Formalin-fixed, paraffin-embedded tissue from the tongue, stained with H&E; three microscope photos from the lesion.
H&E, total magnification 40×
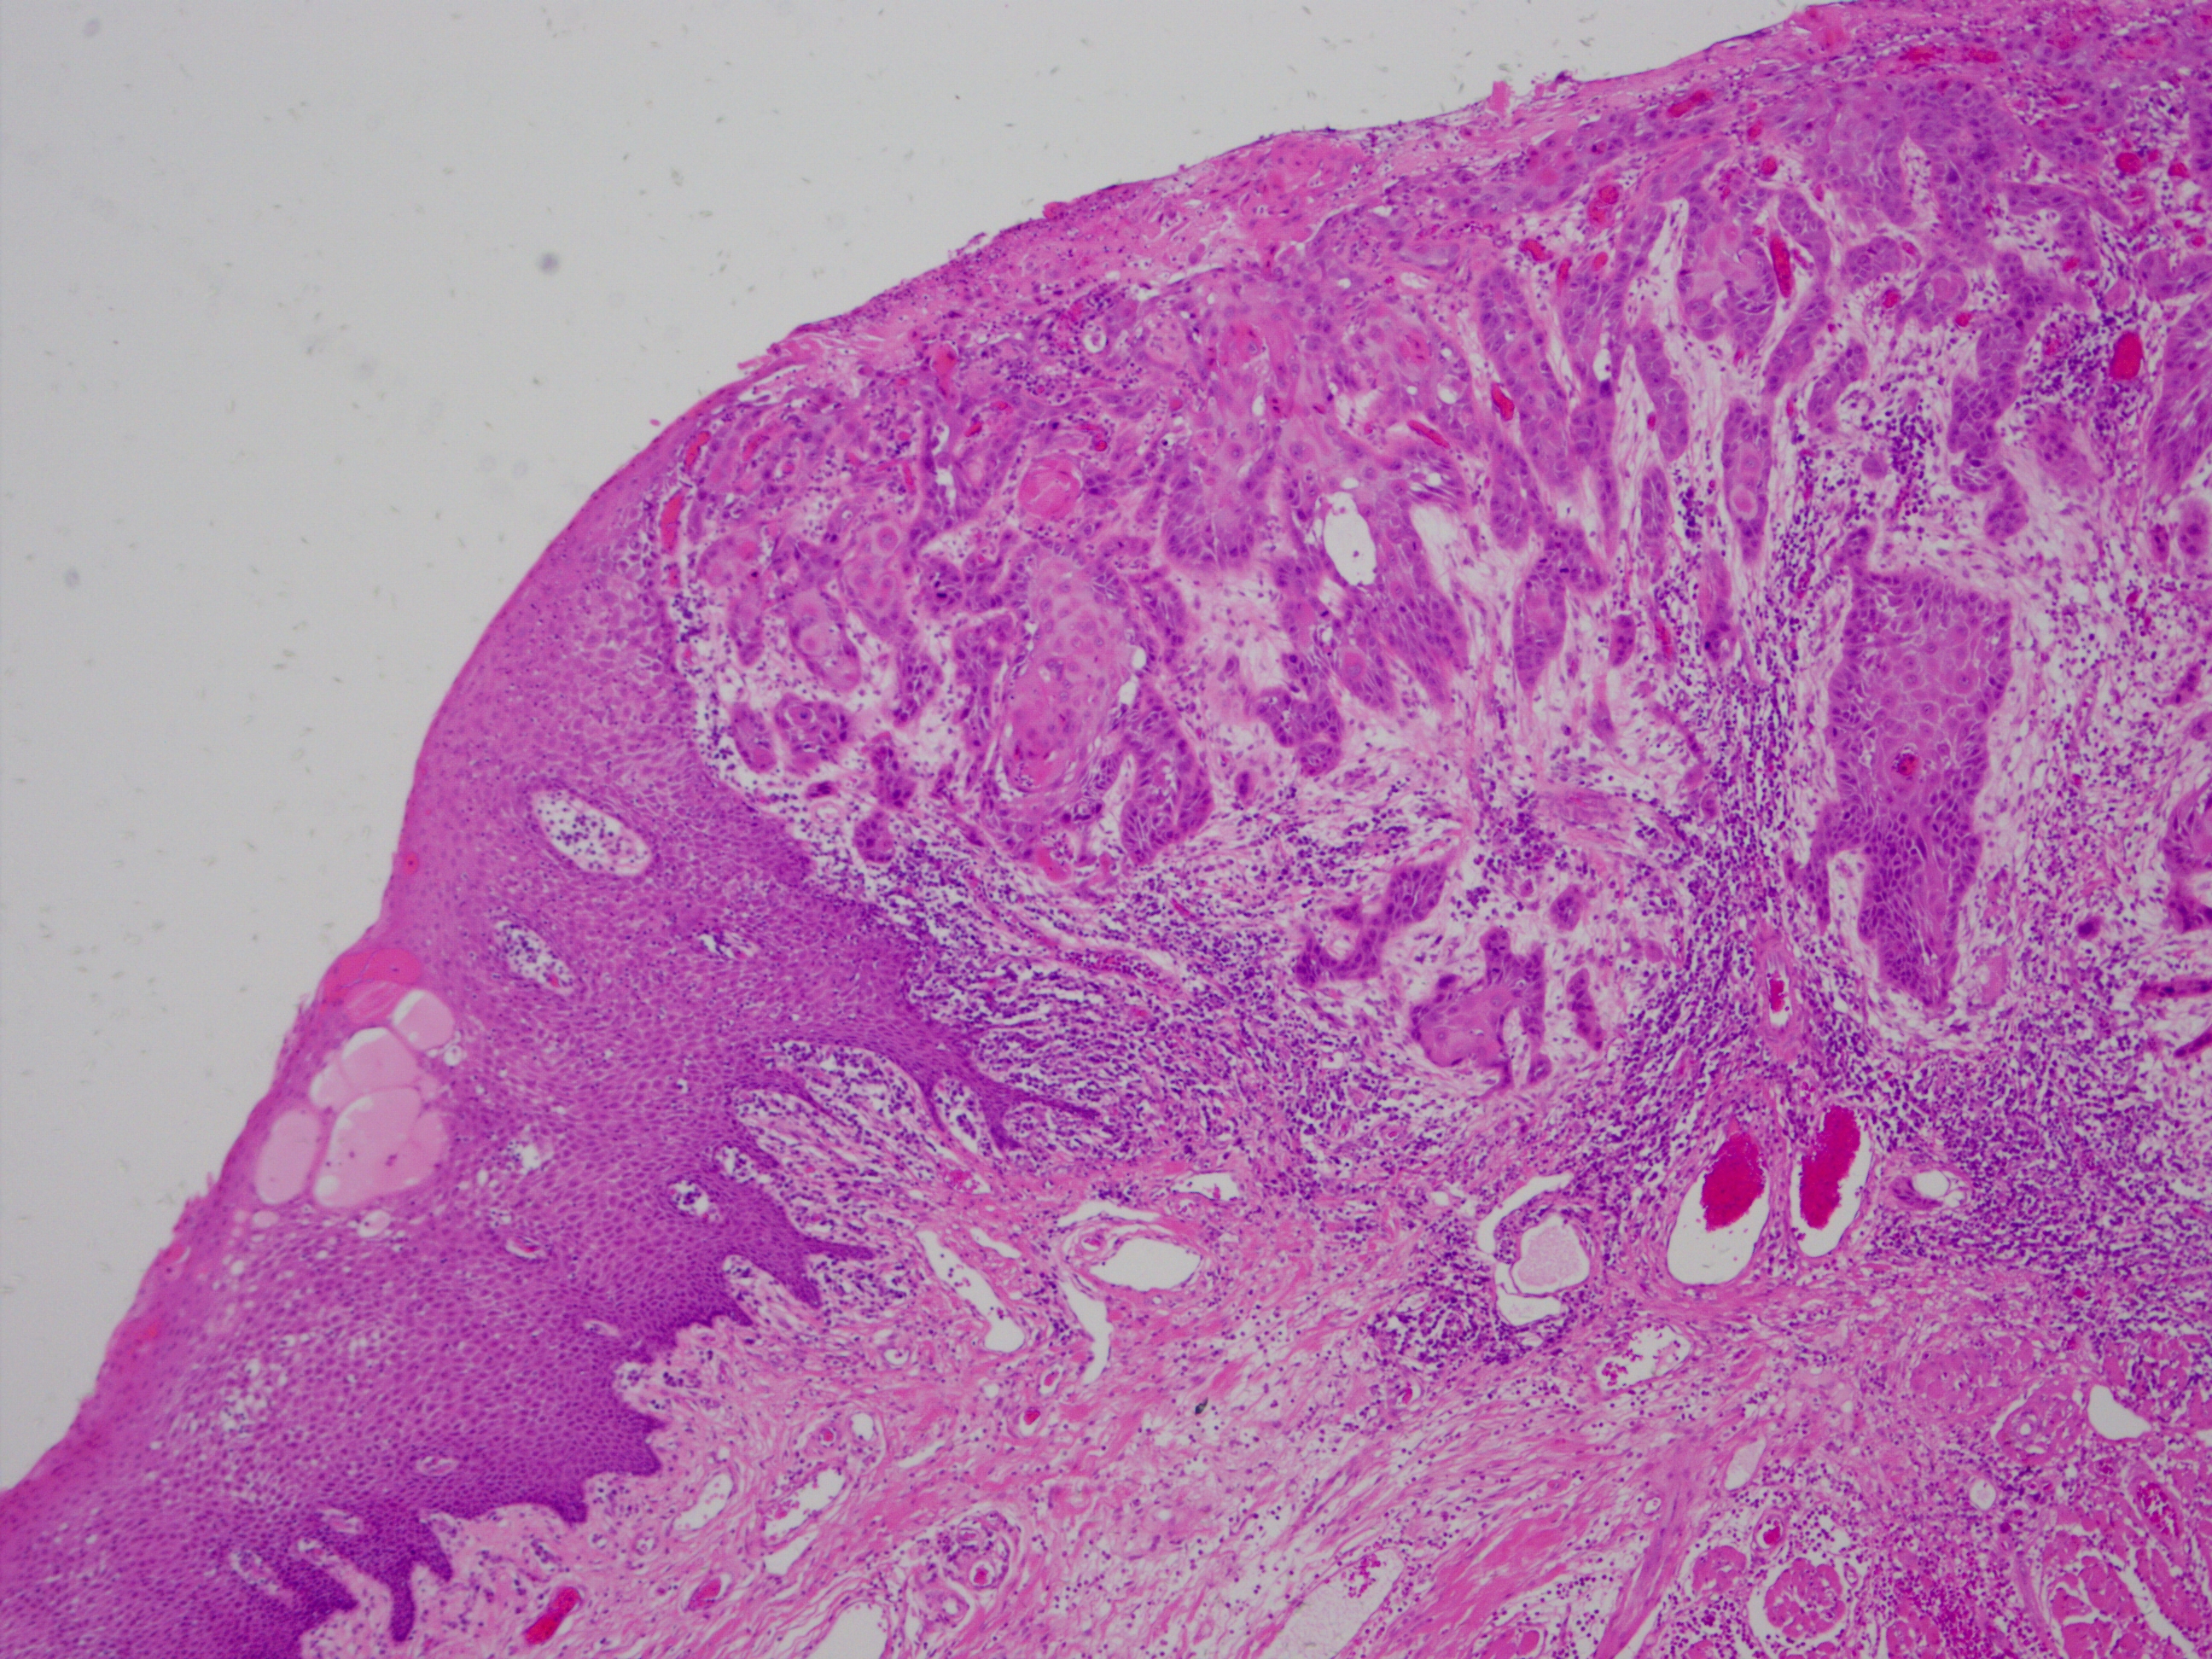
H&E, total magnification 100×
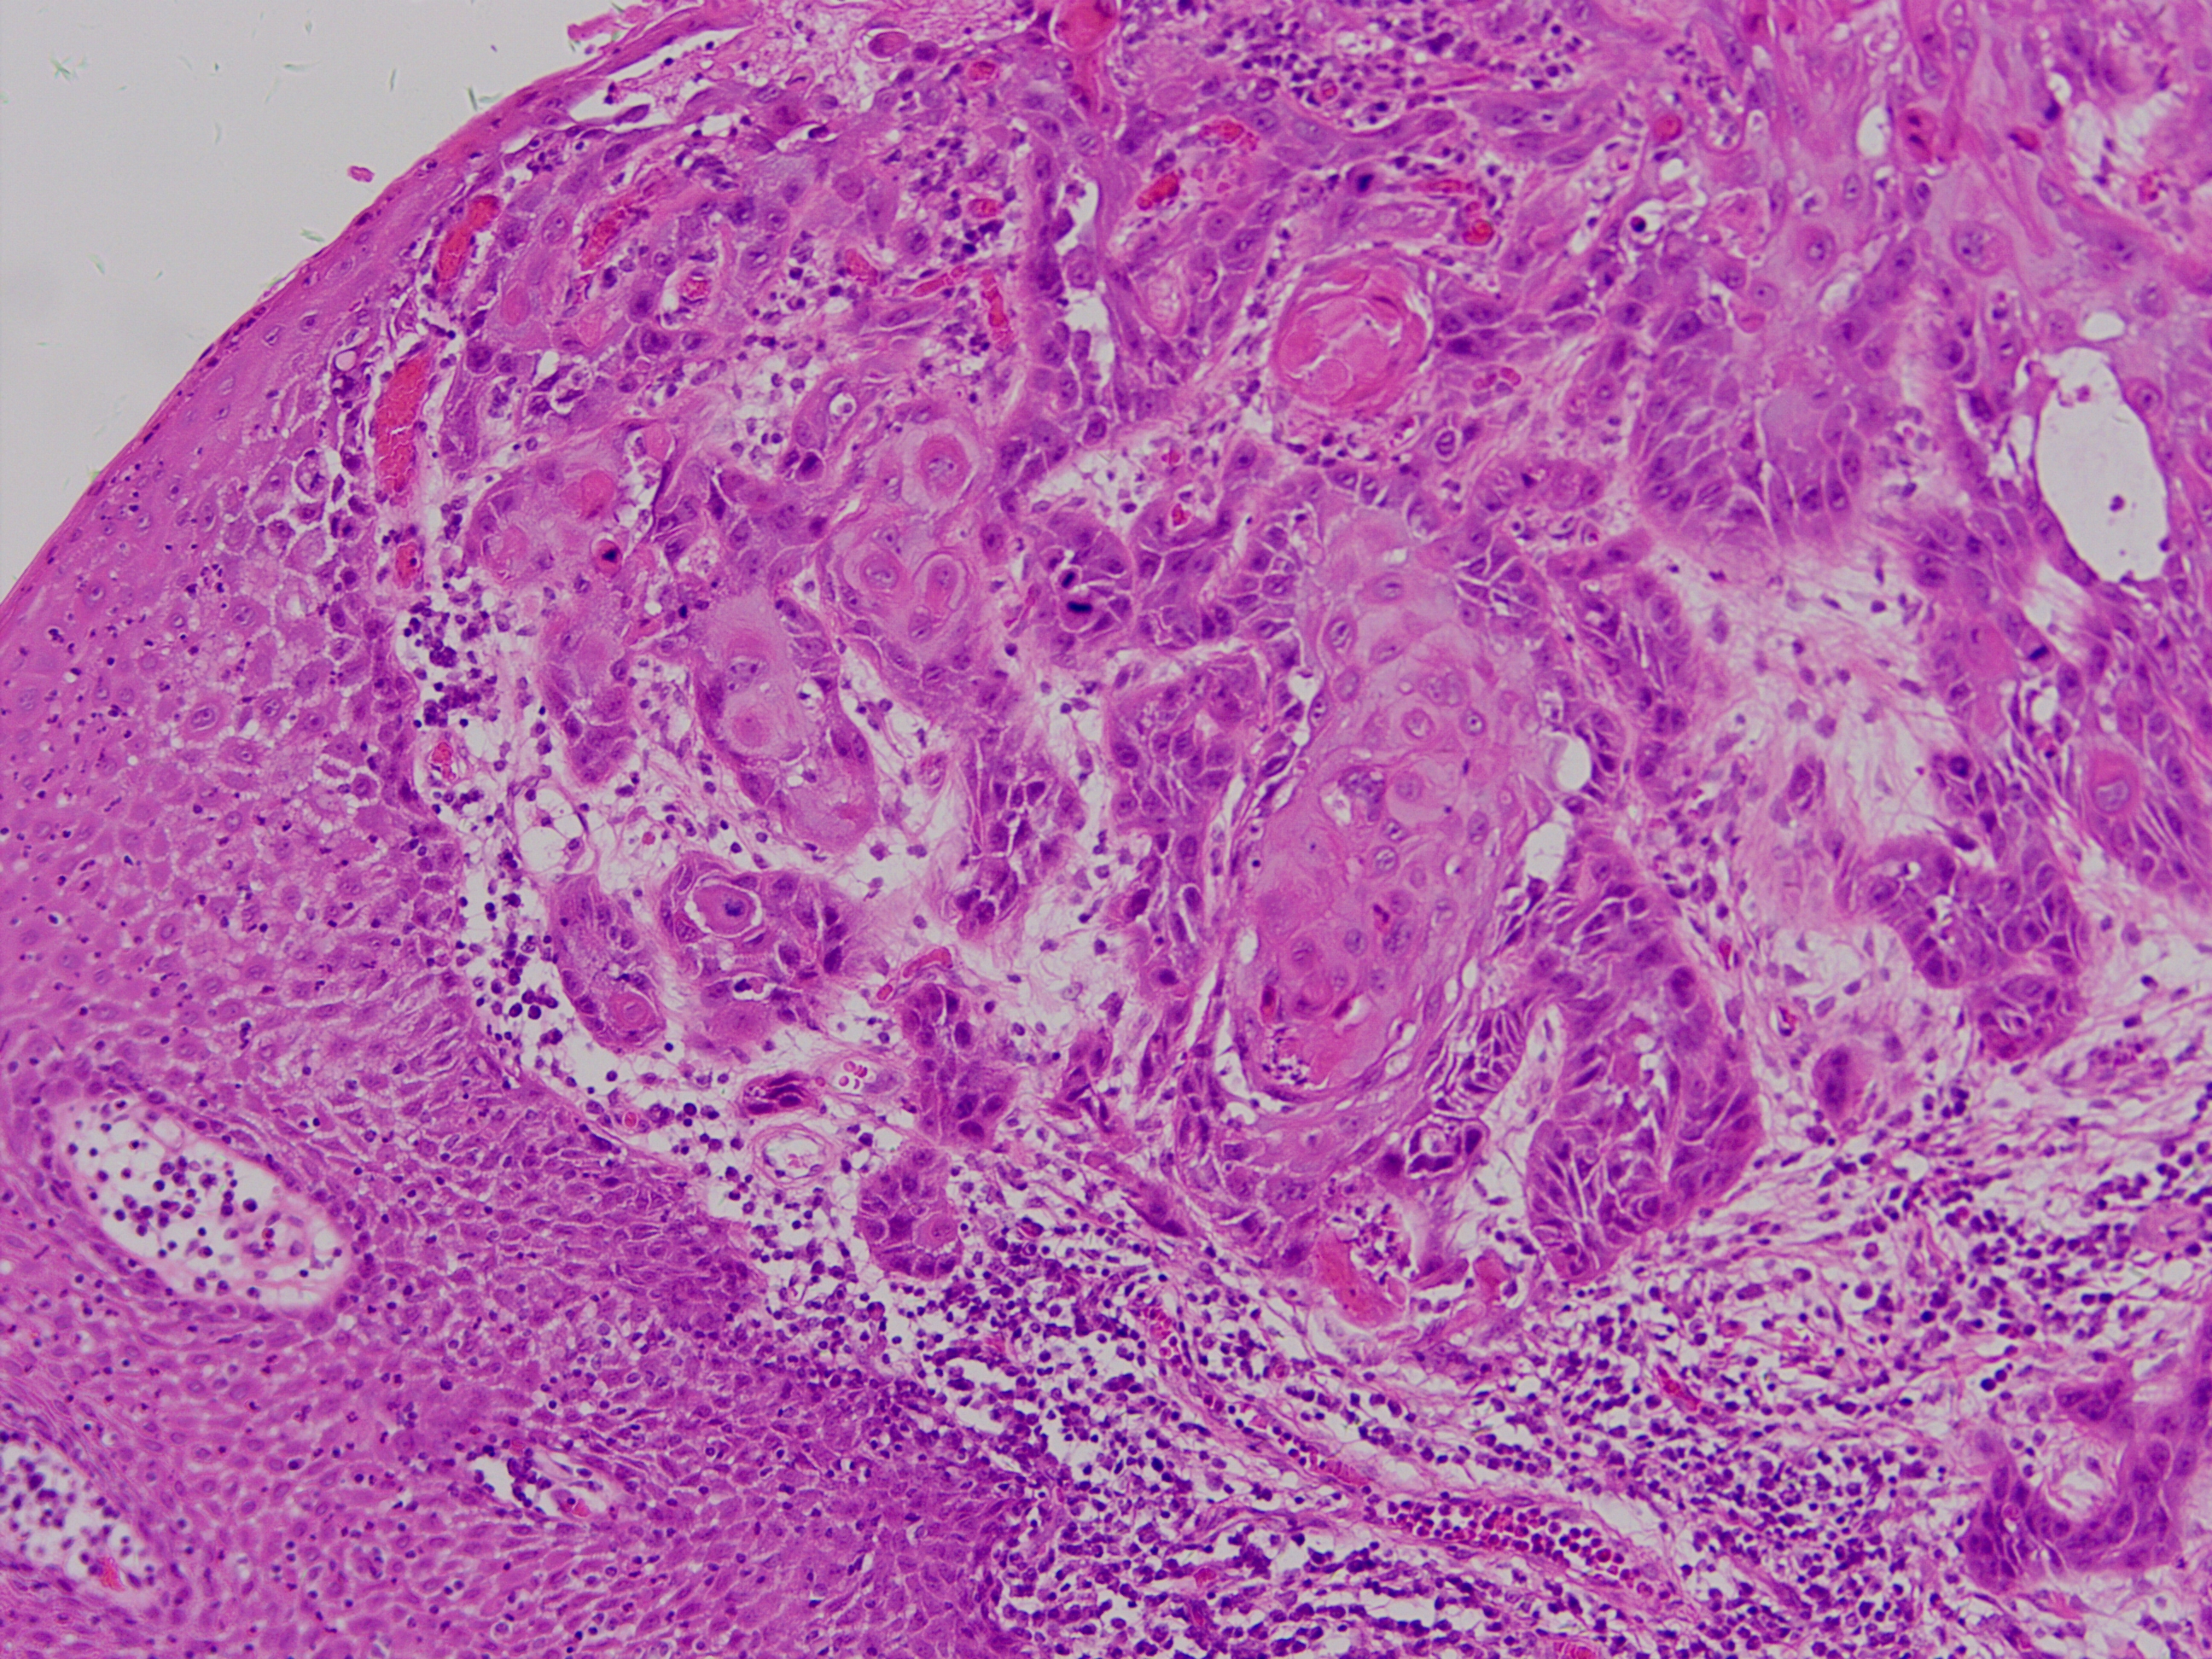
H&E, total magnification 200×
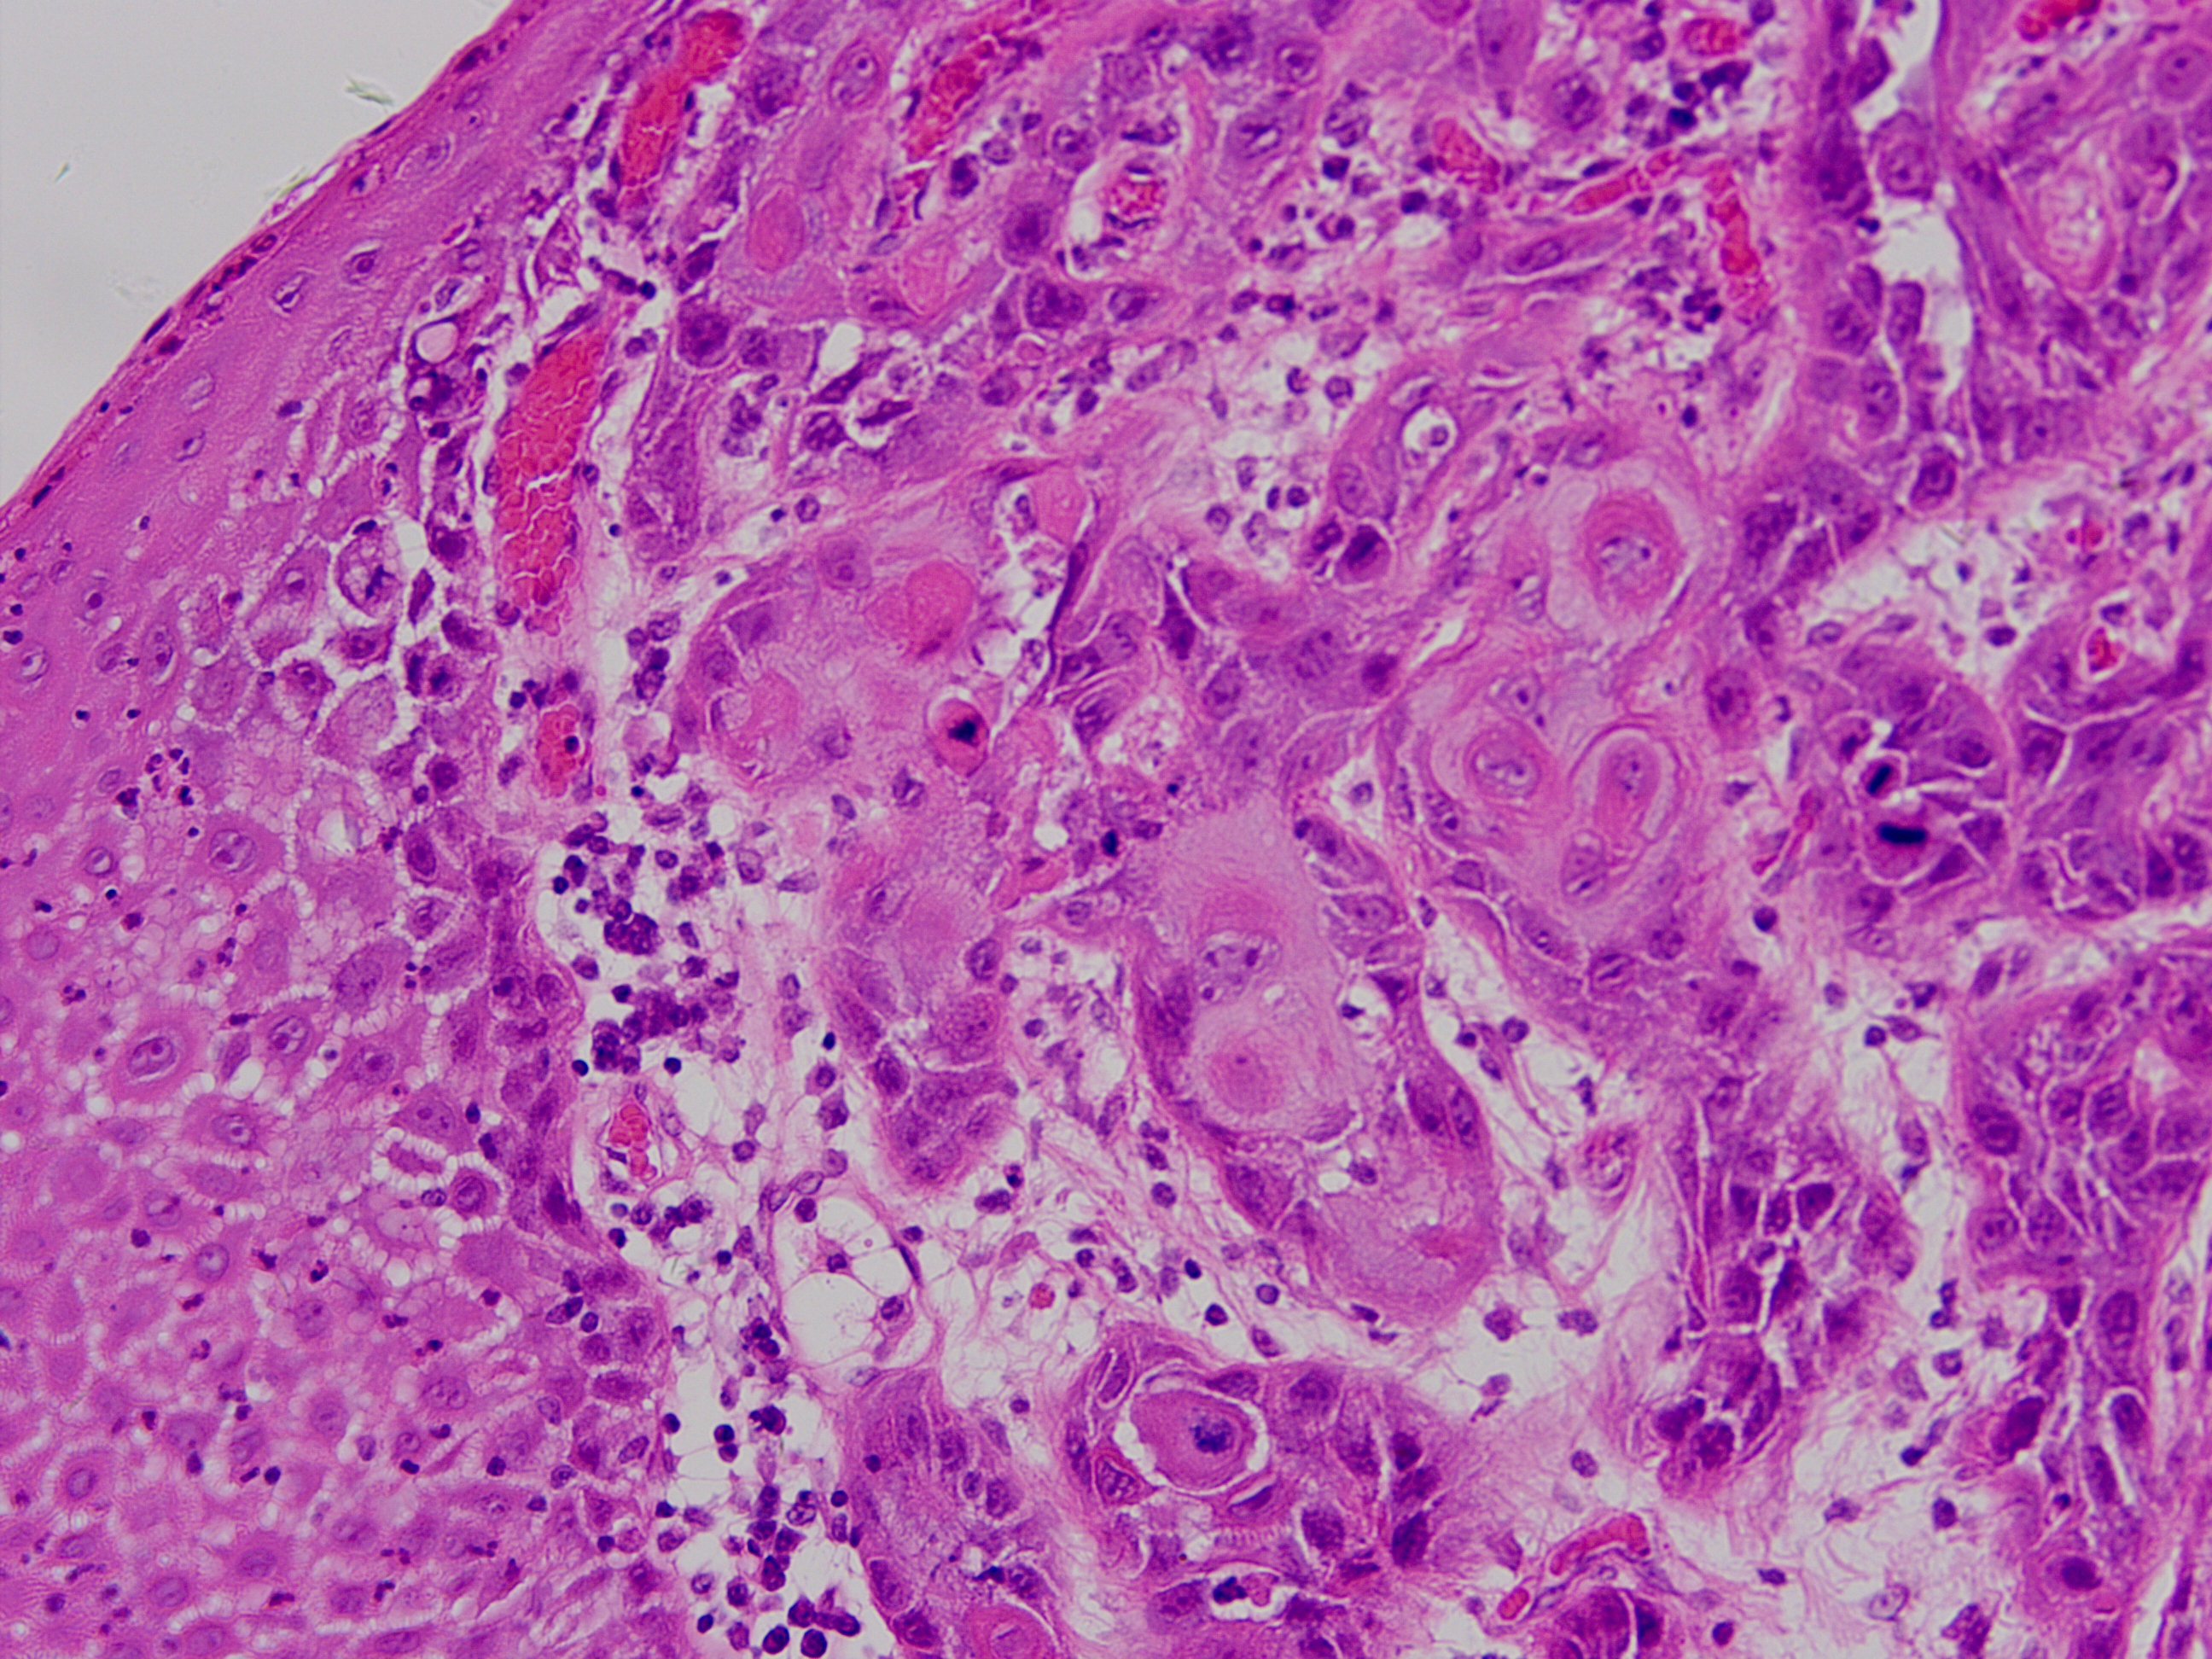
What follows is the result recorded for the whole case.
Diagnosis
Oral squamous cell carcinoma, moderately differentiated.